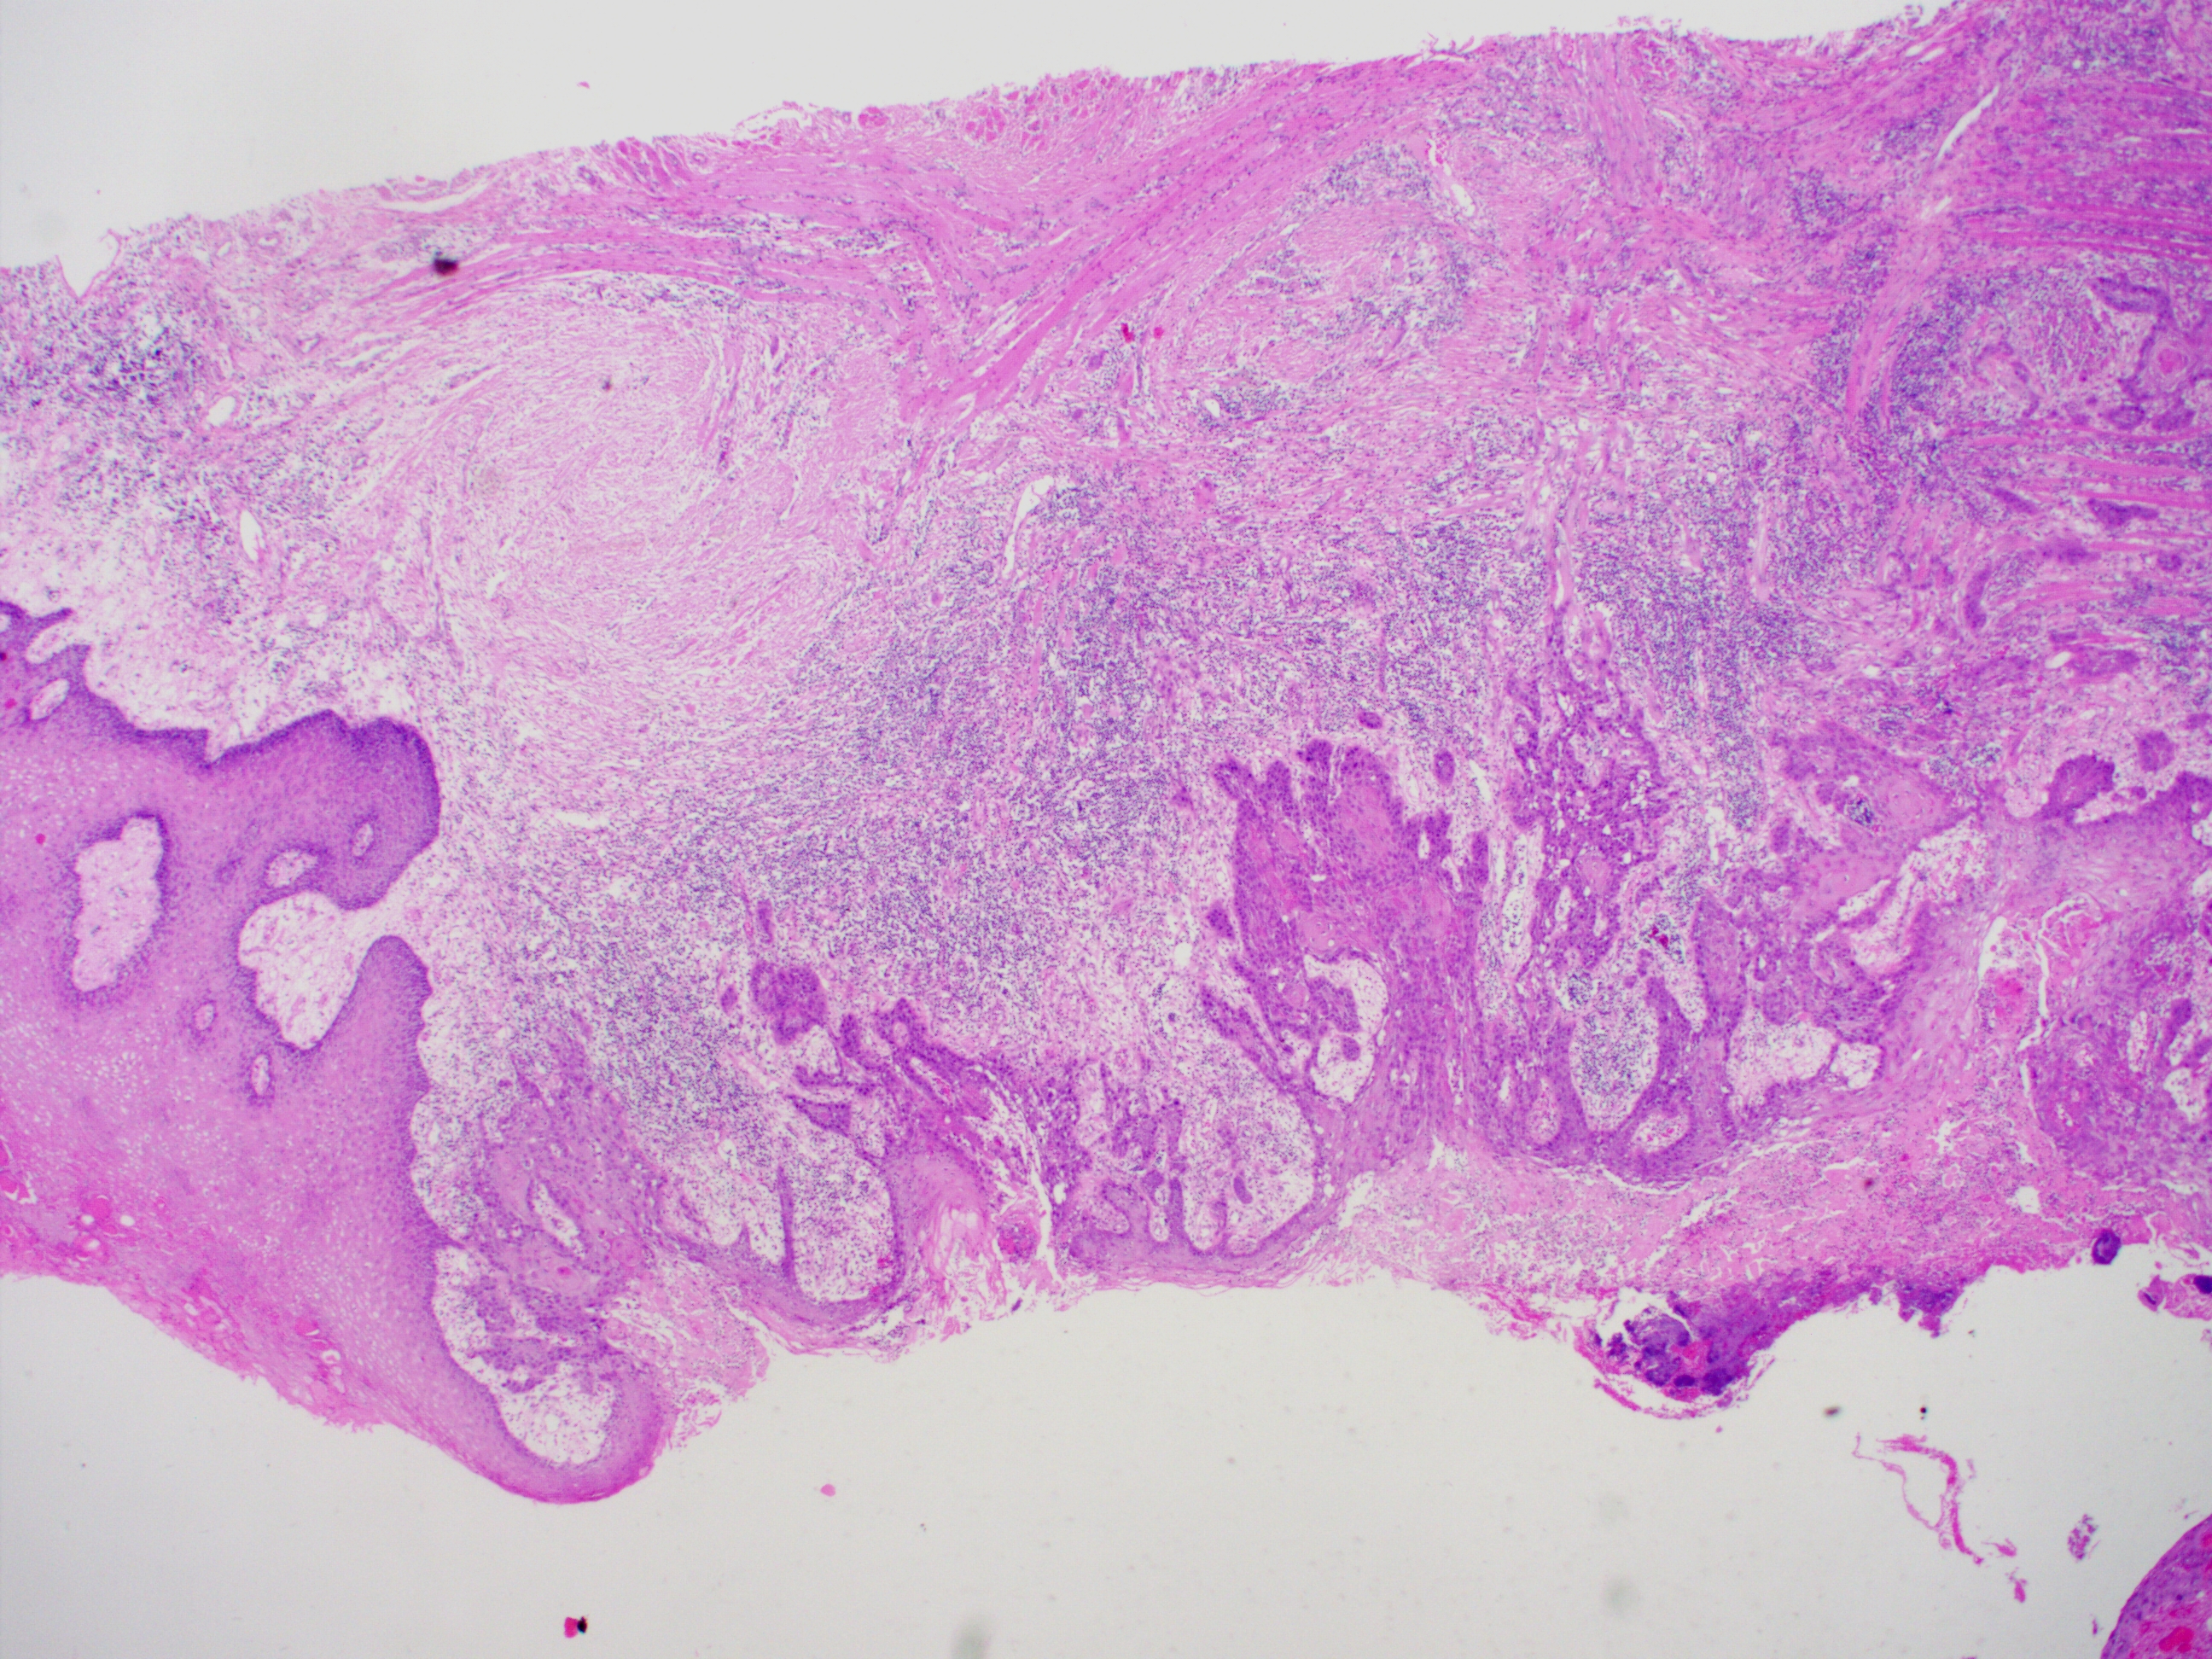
View 1: ×20.
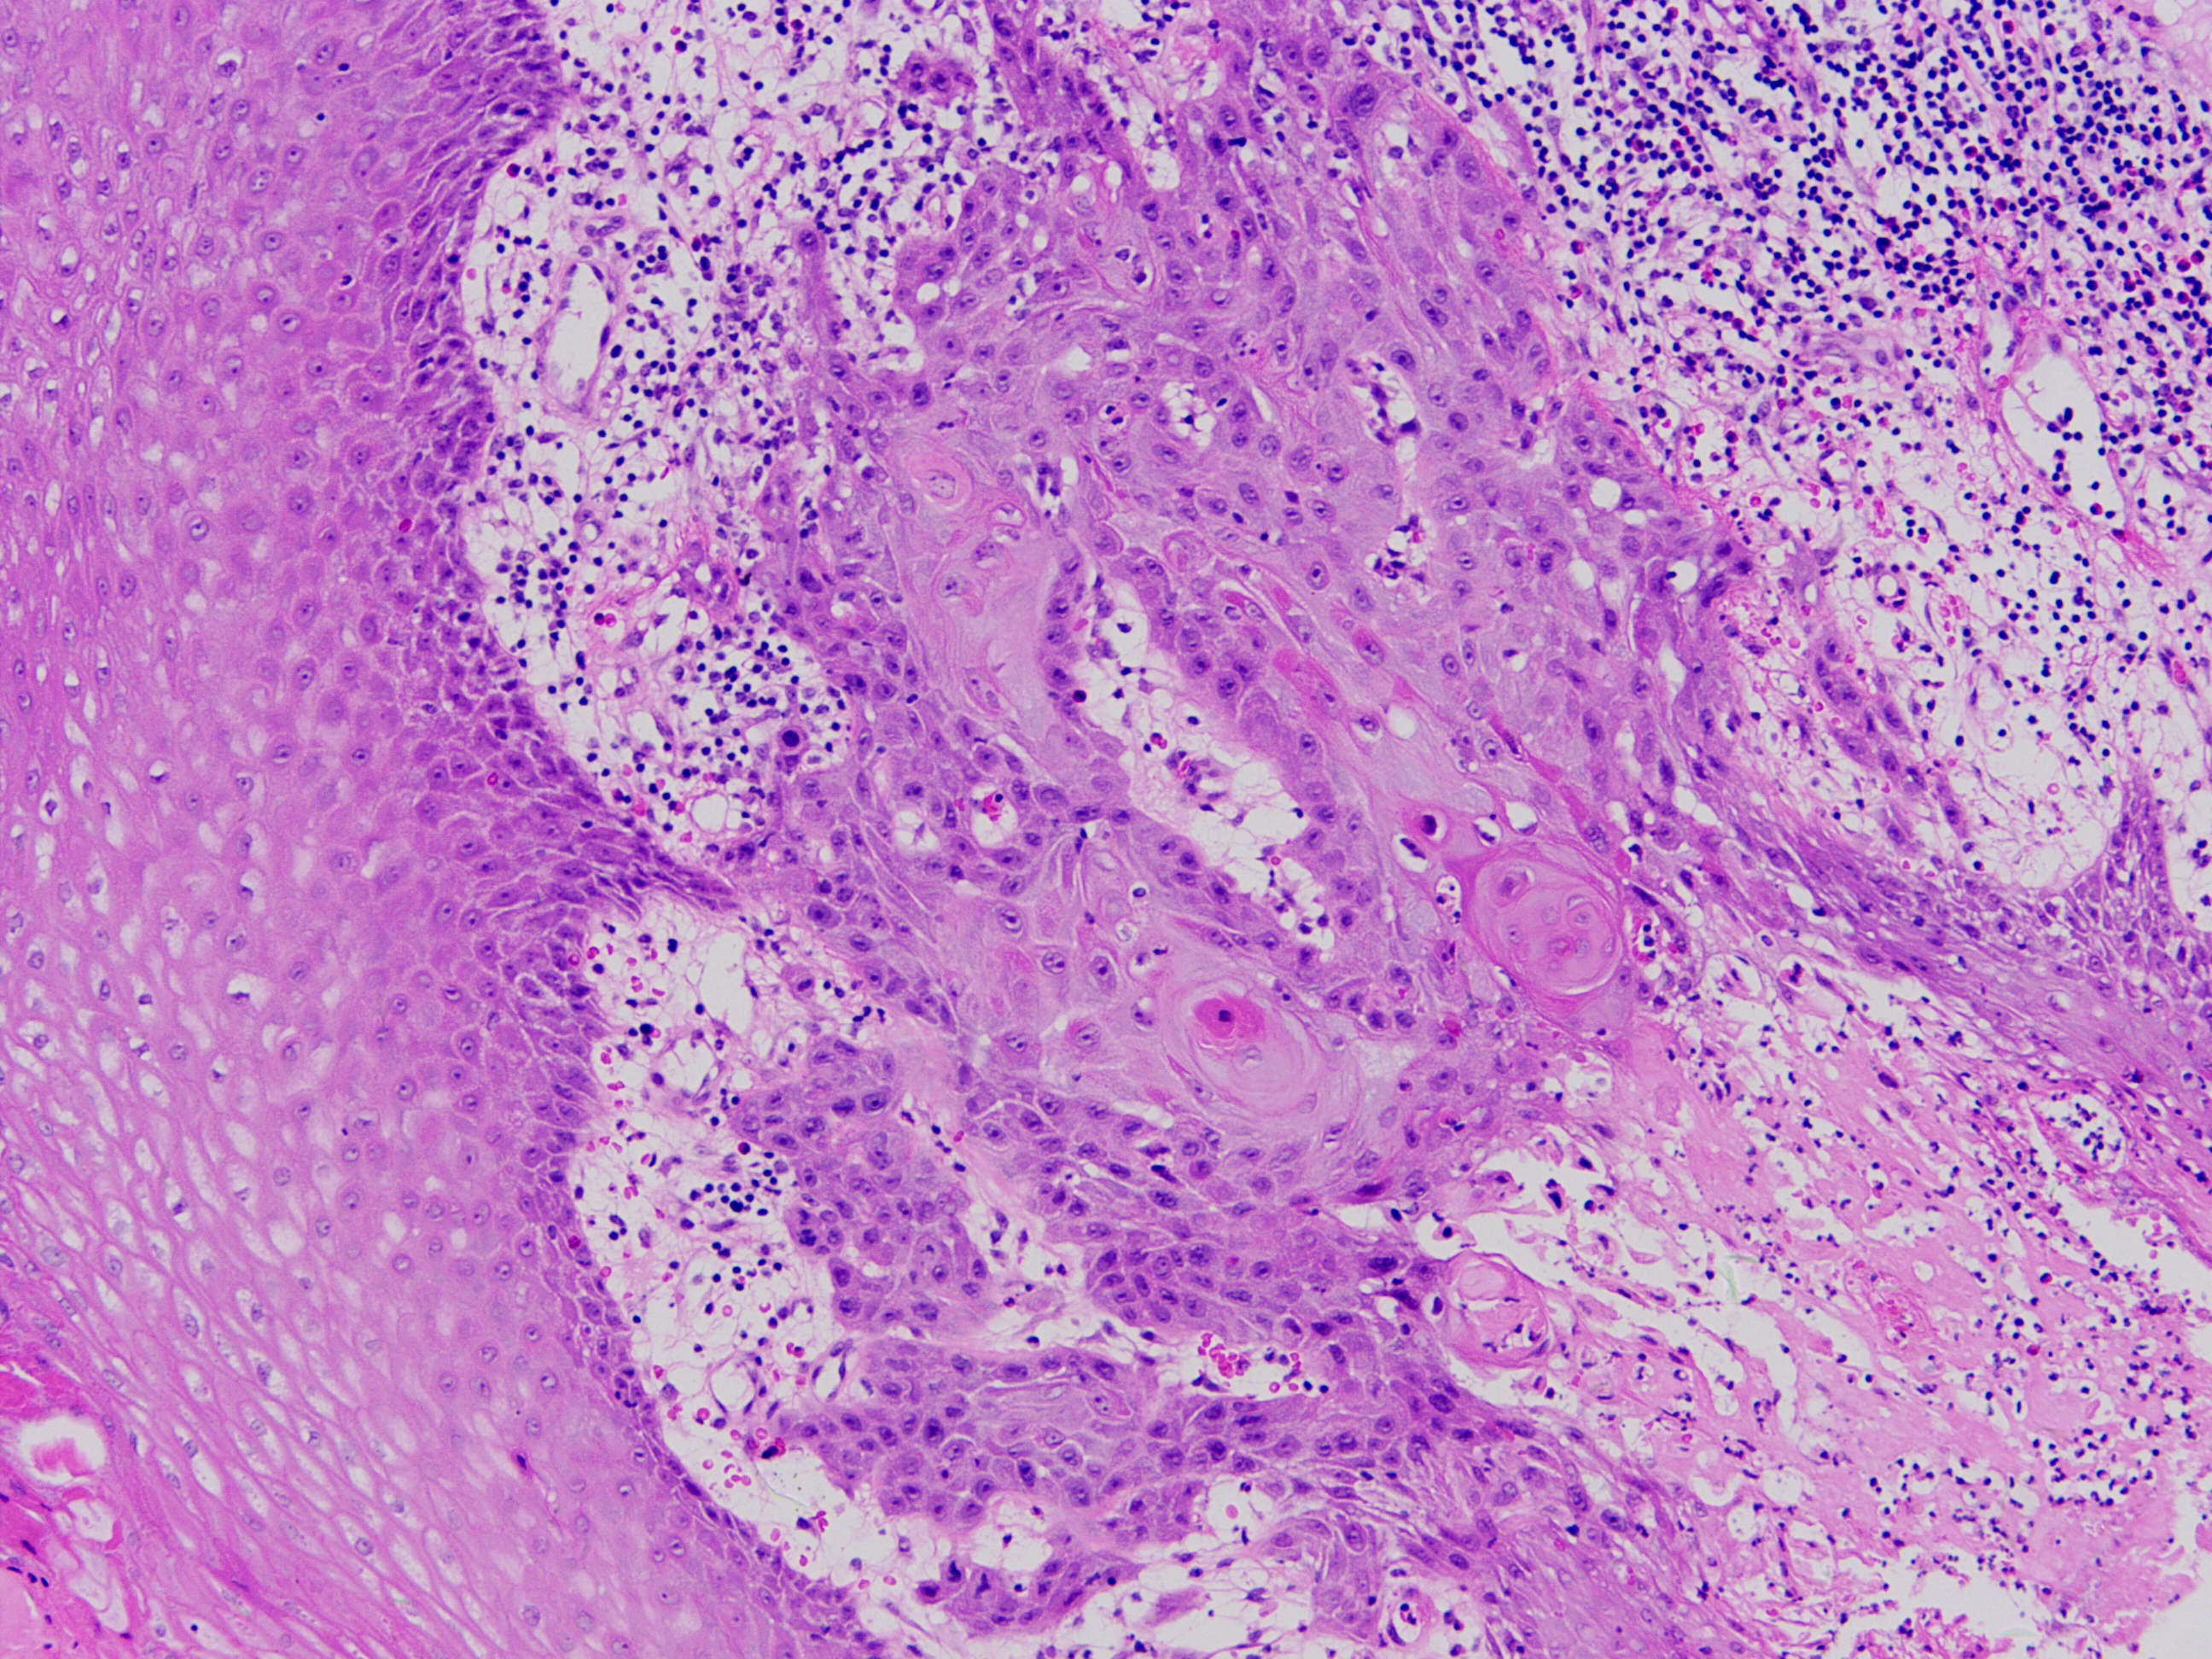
View 2: ×100.
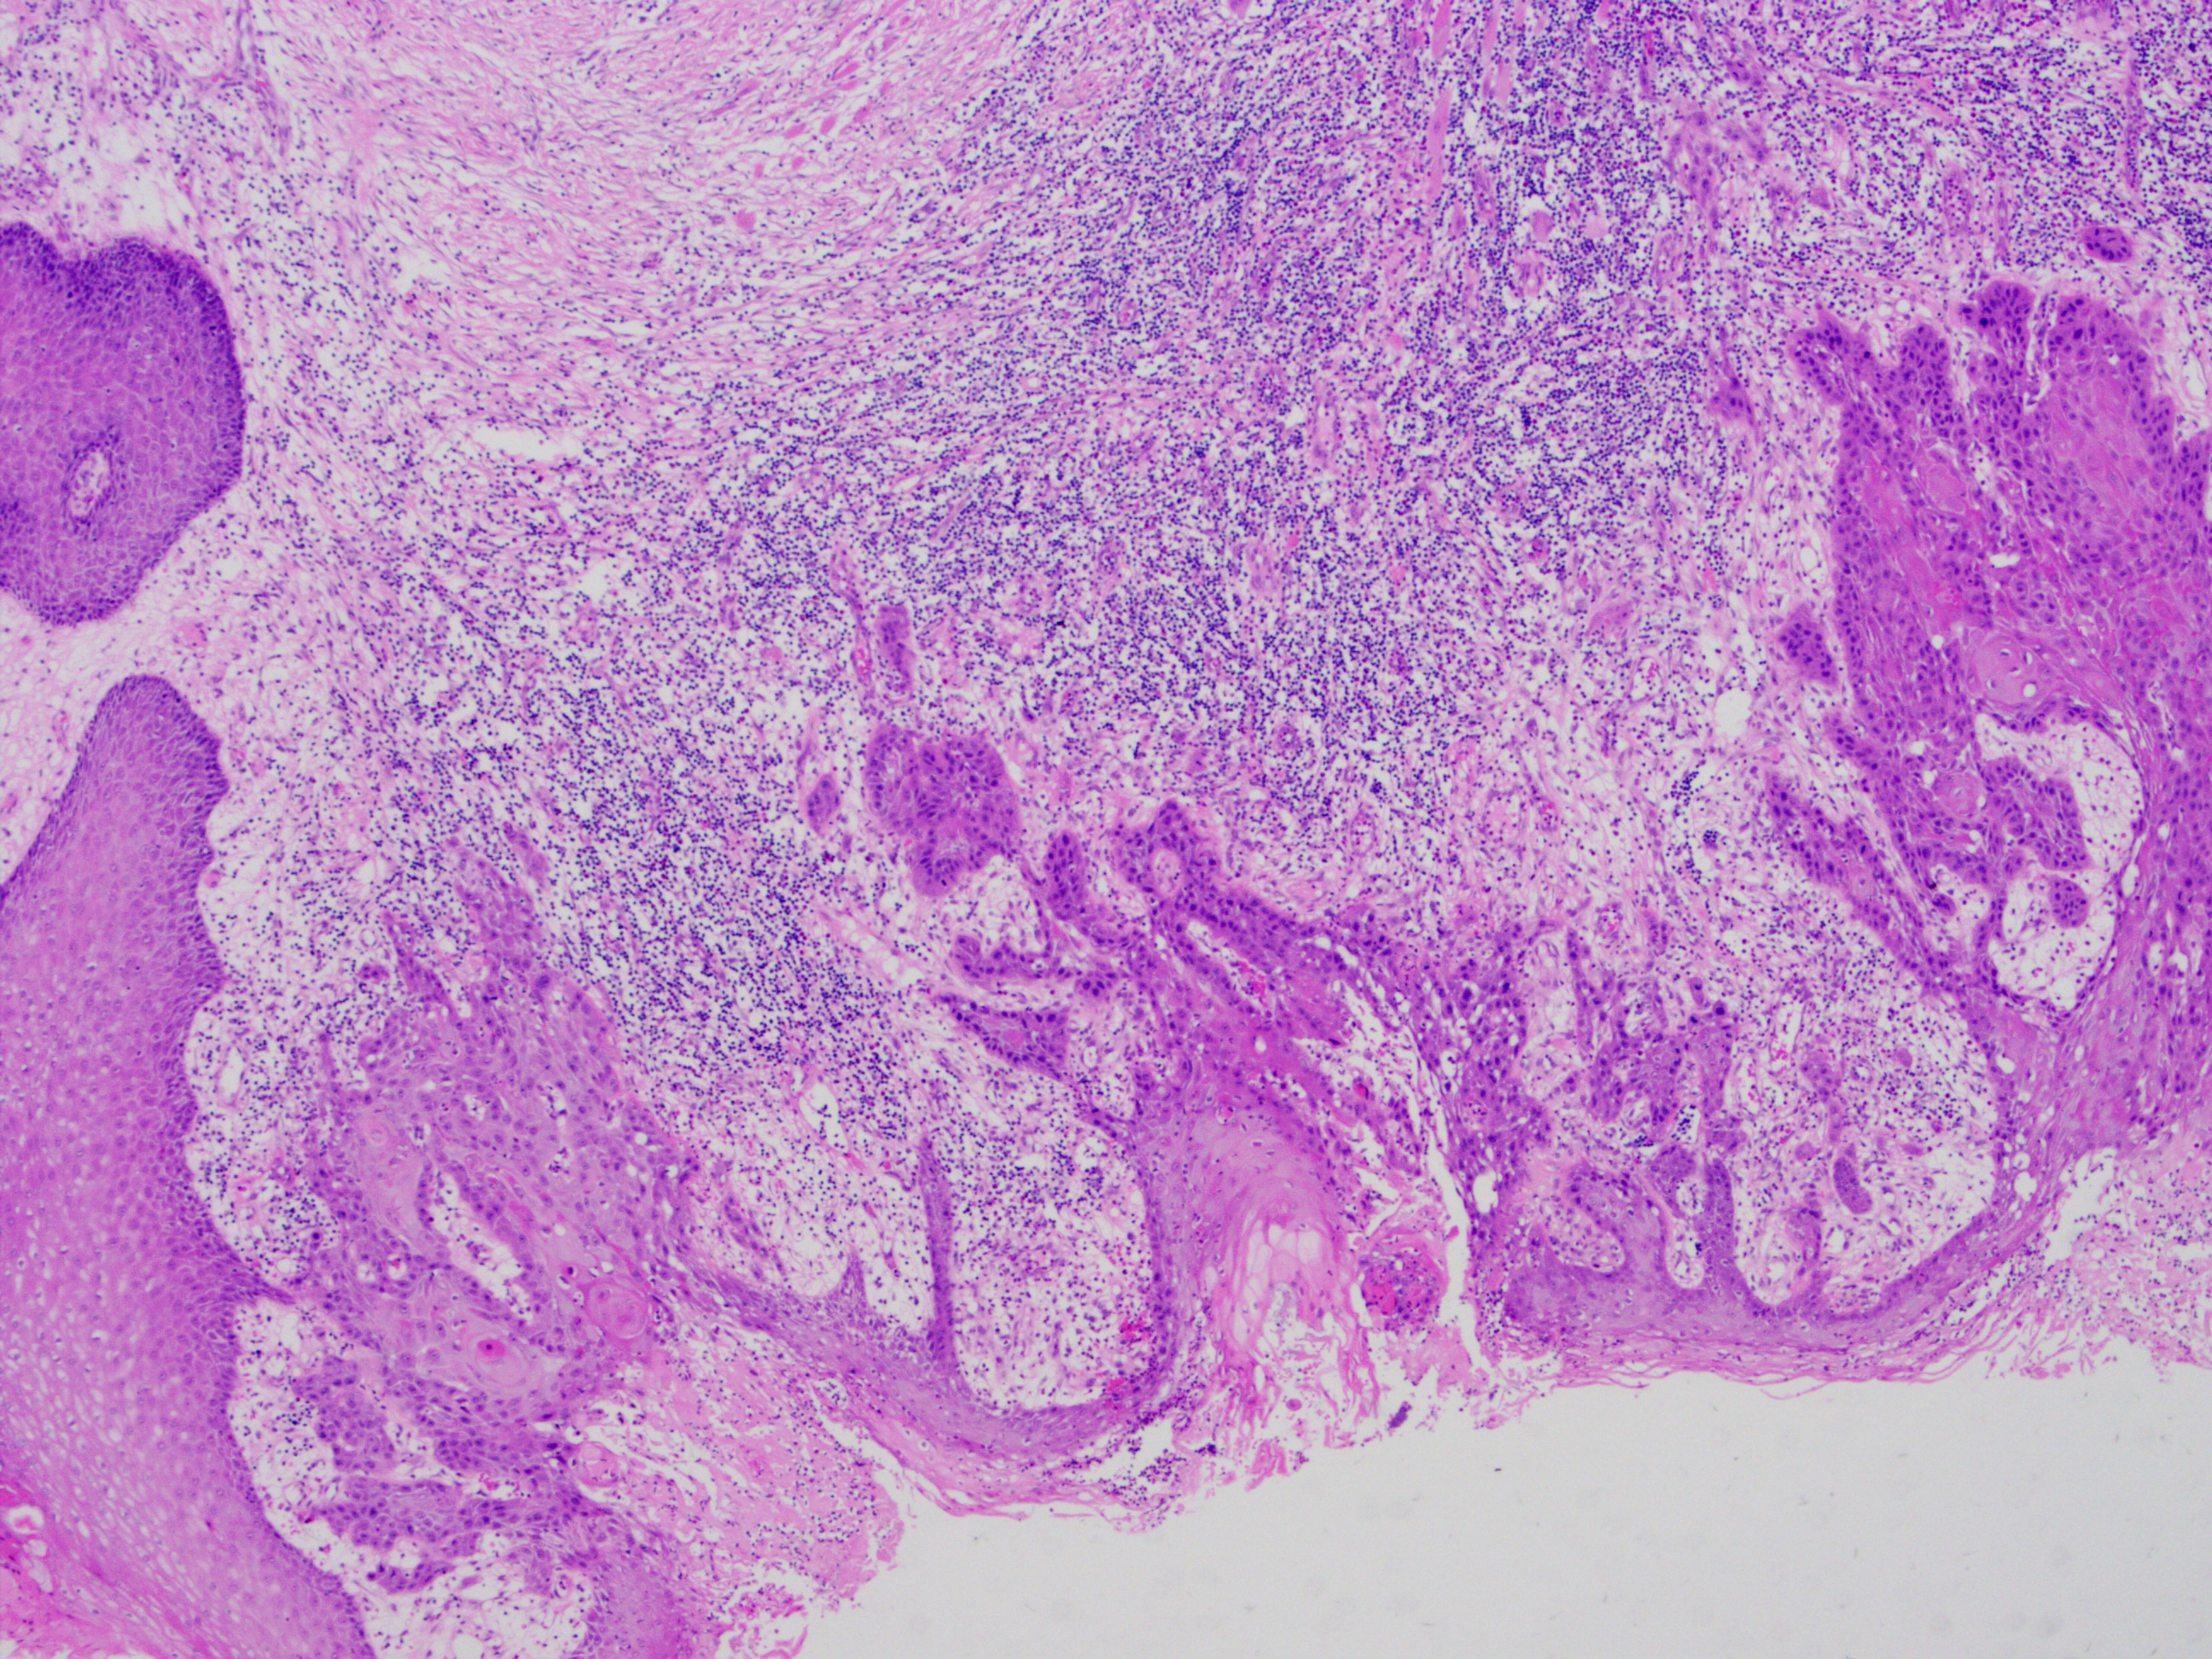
View 3: ×40.
Formalin-fixed, paraffin-embedded tissue from the tongue, stained with H&E; three microscope photos from the lesion.
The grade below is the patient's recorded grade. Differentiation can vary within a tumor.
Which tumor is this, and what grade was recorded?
Squamous cell carcinoma, well differentiated.